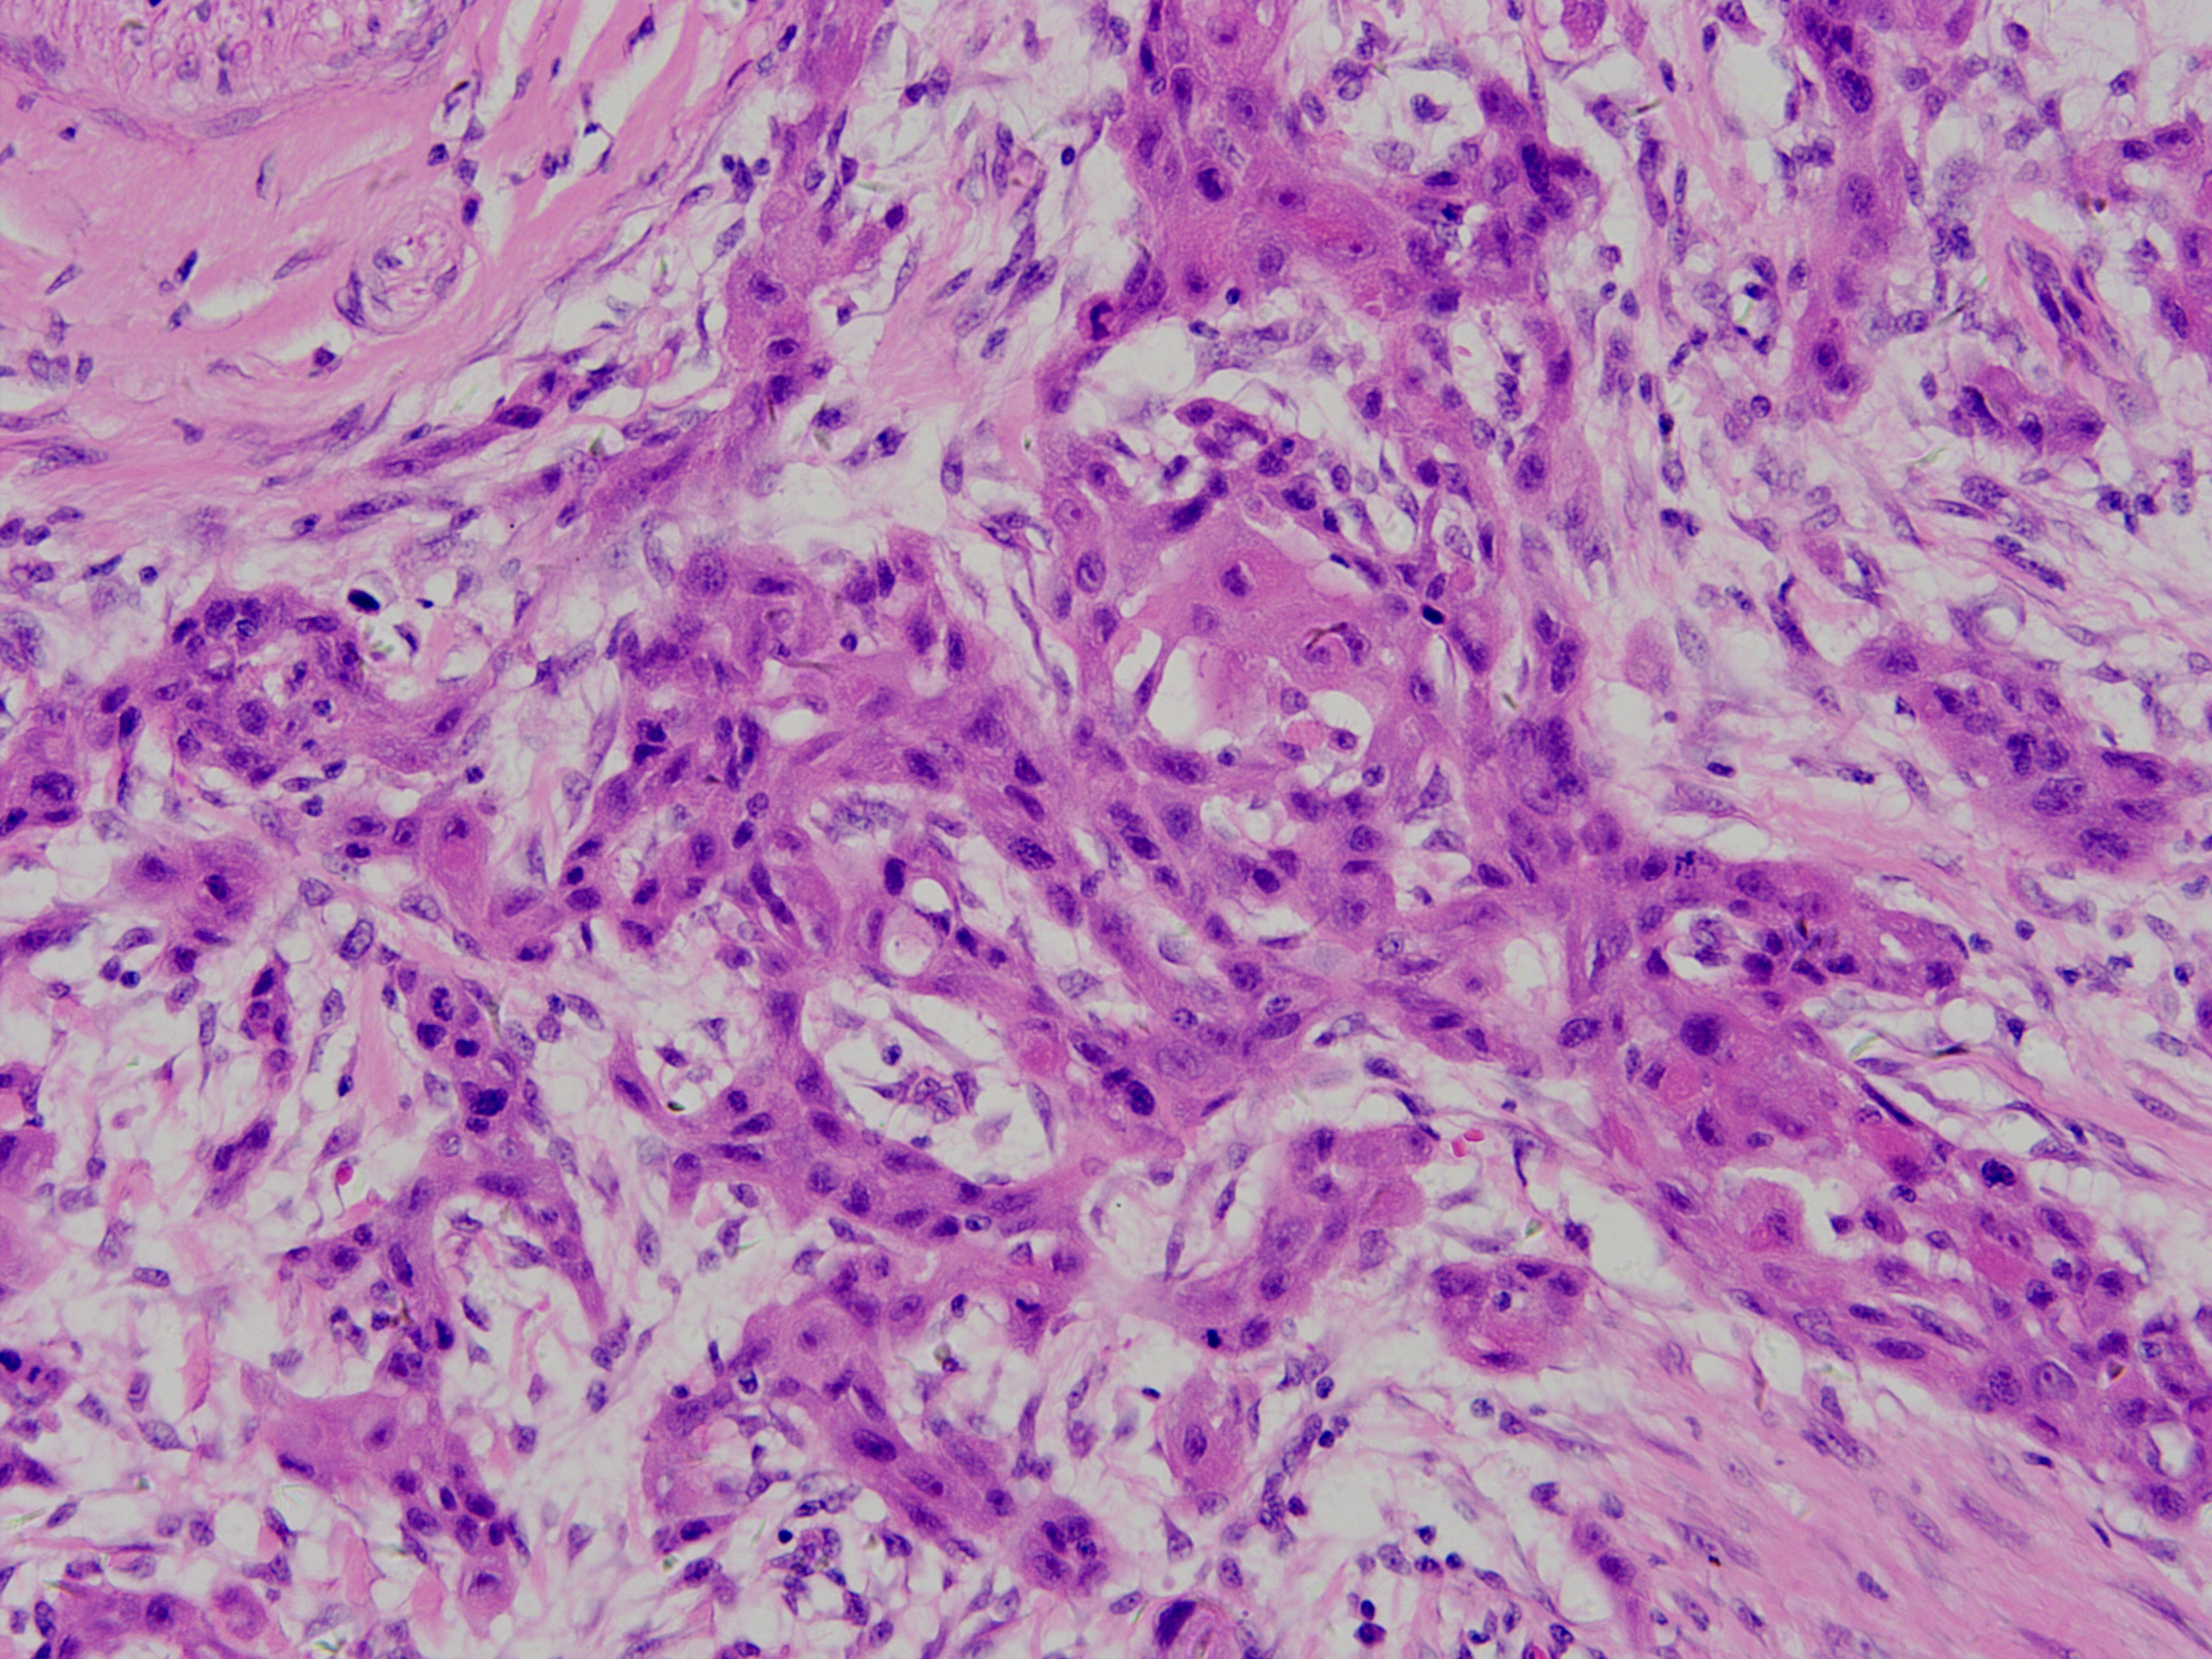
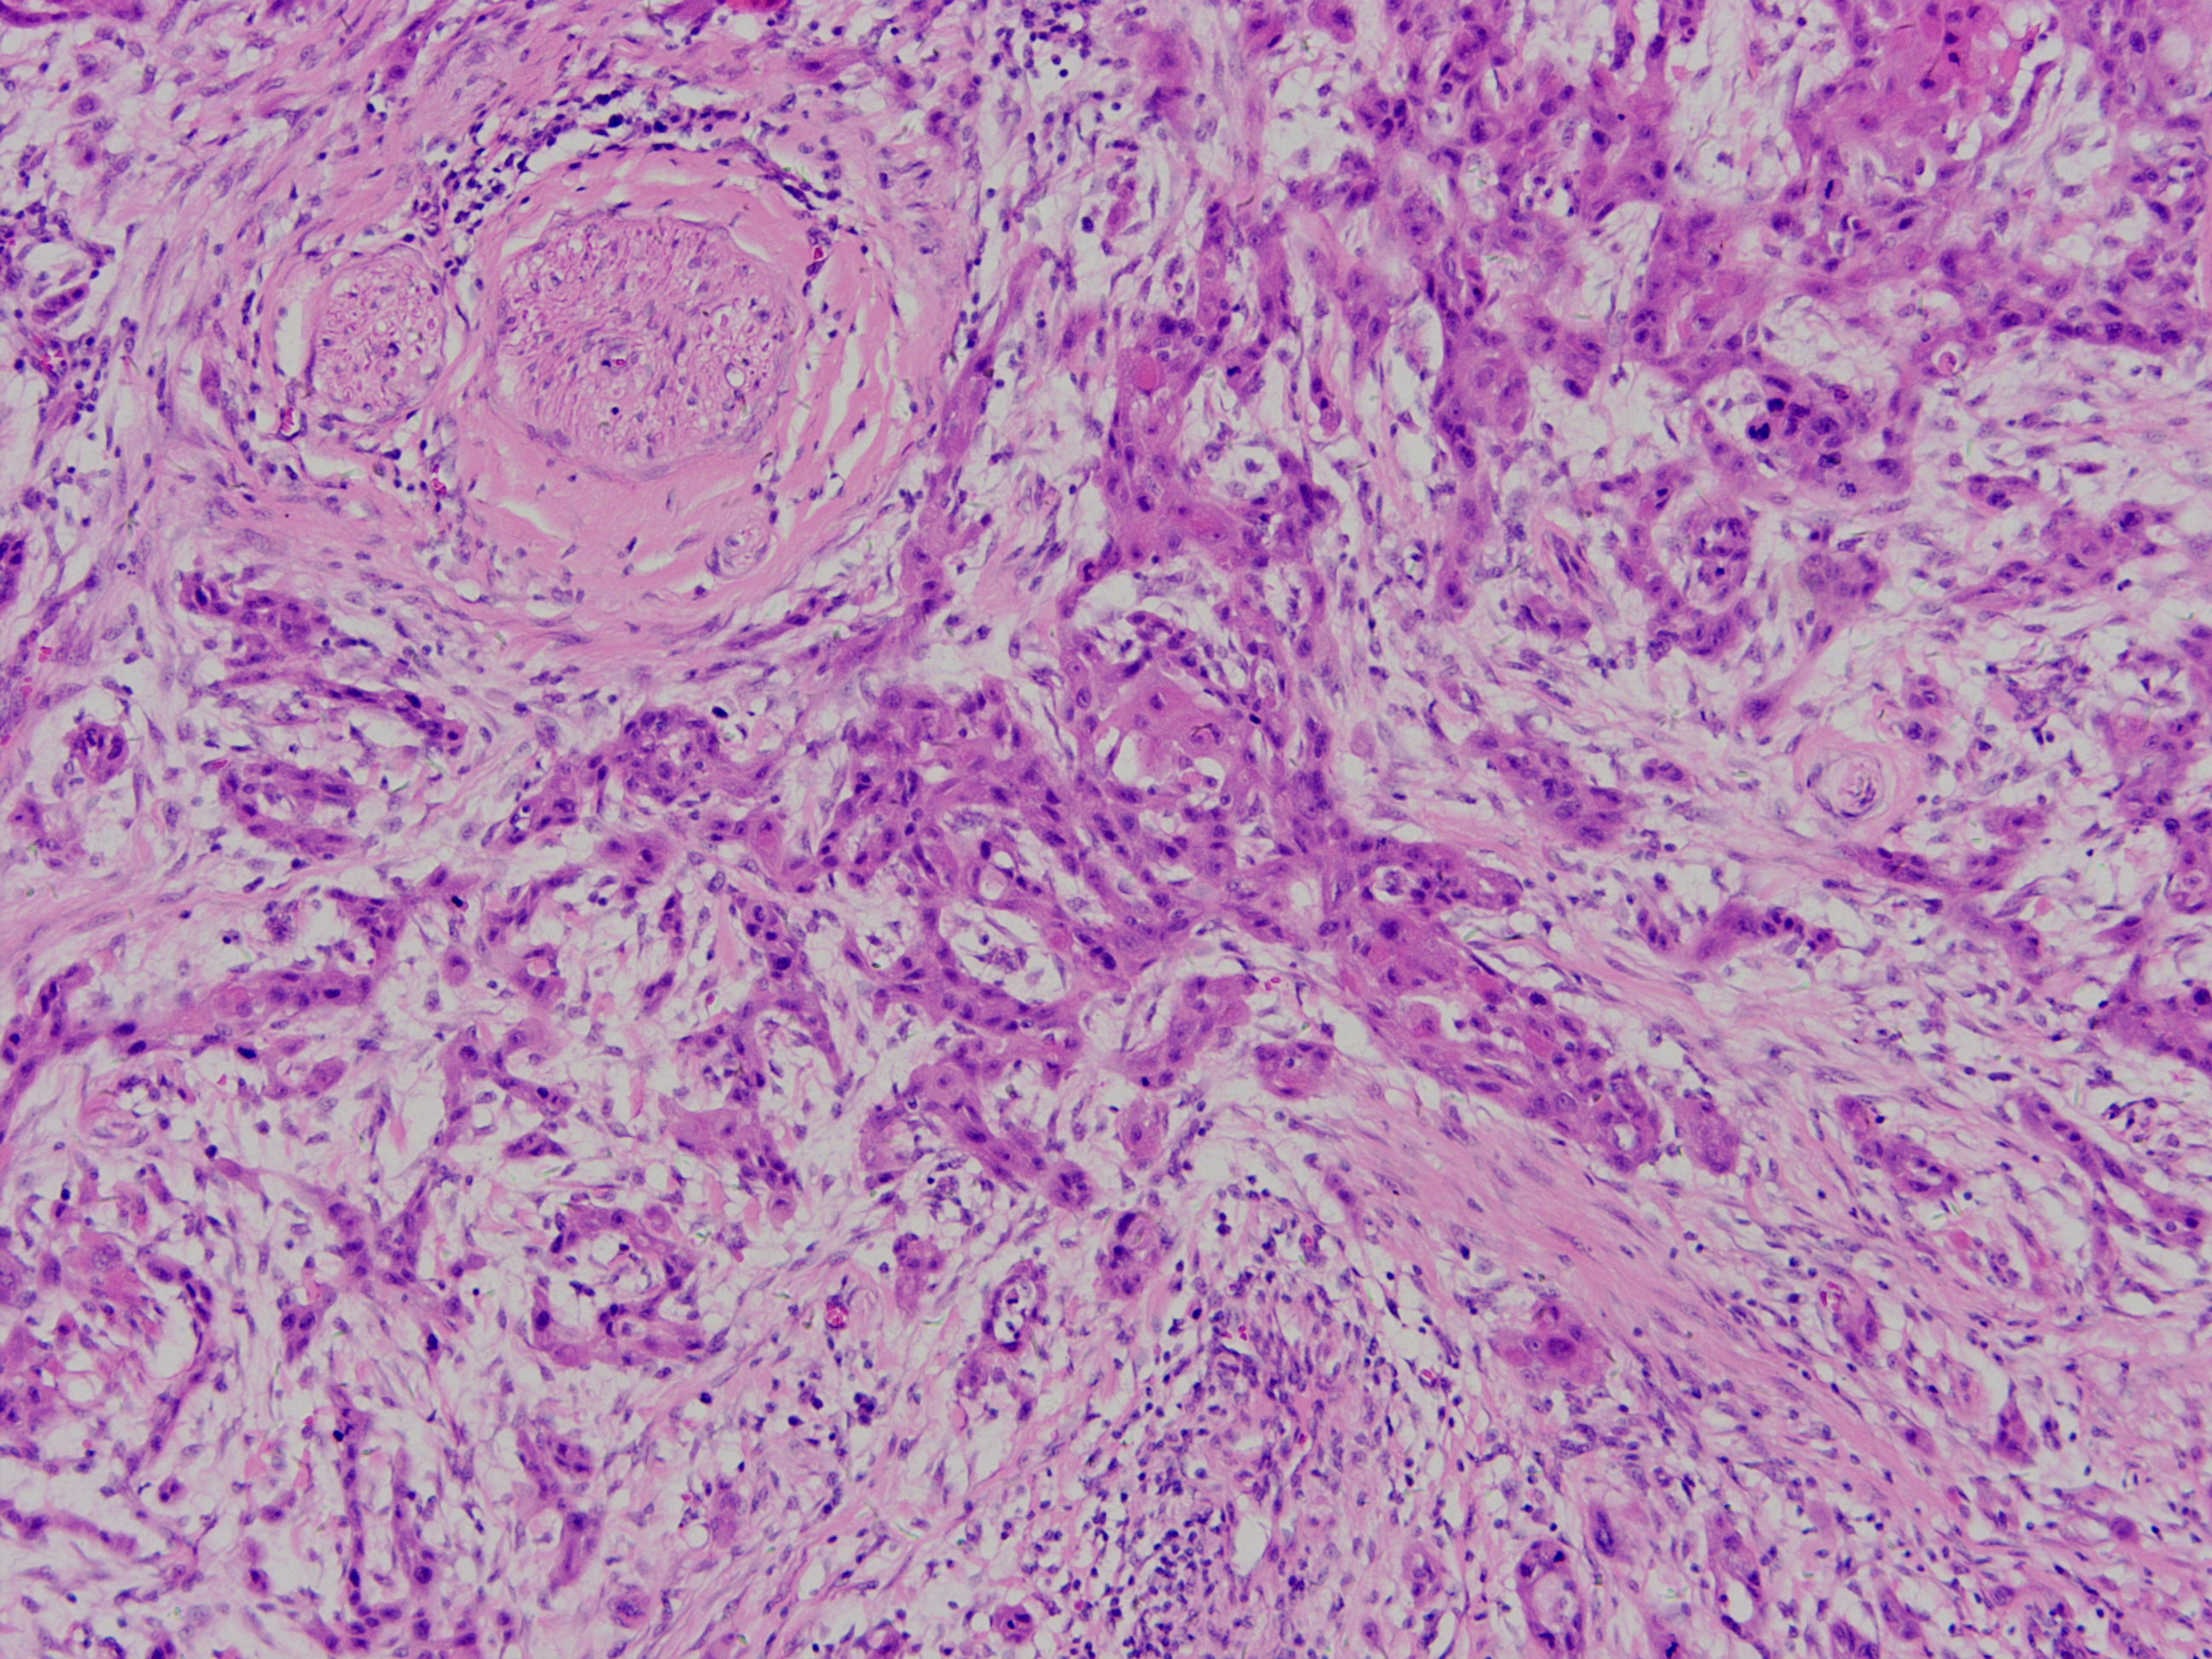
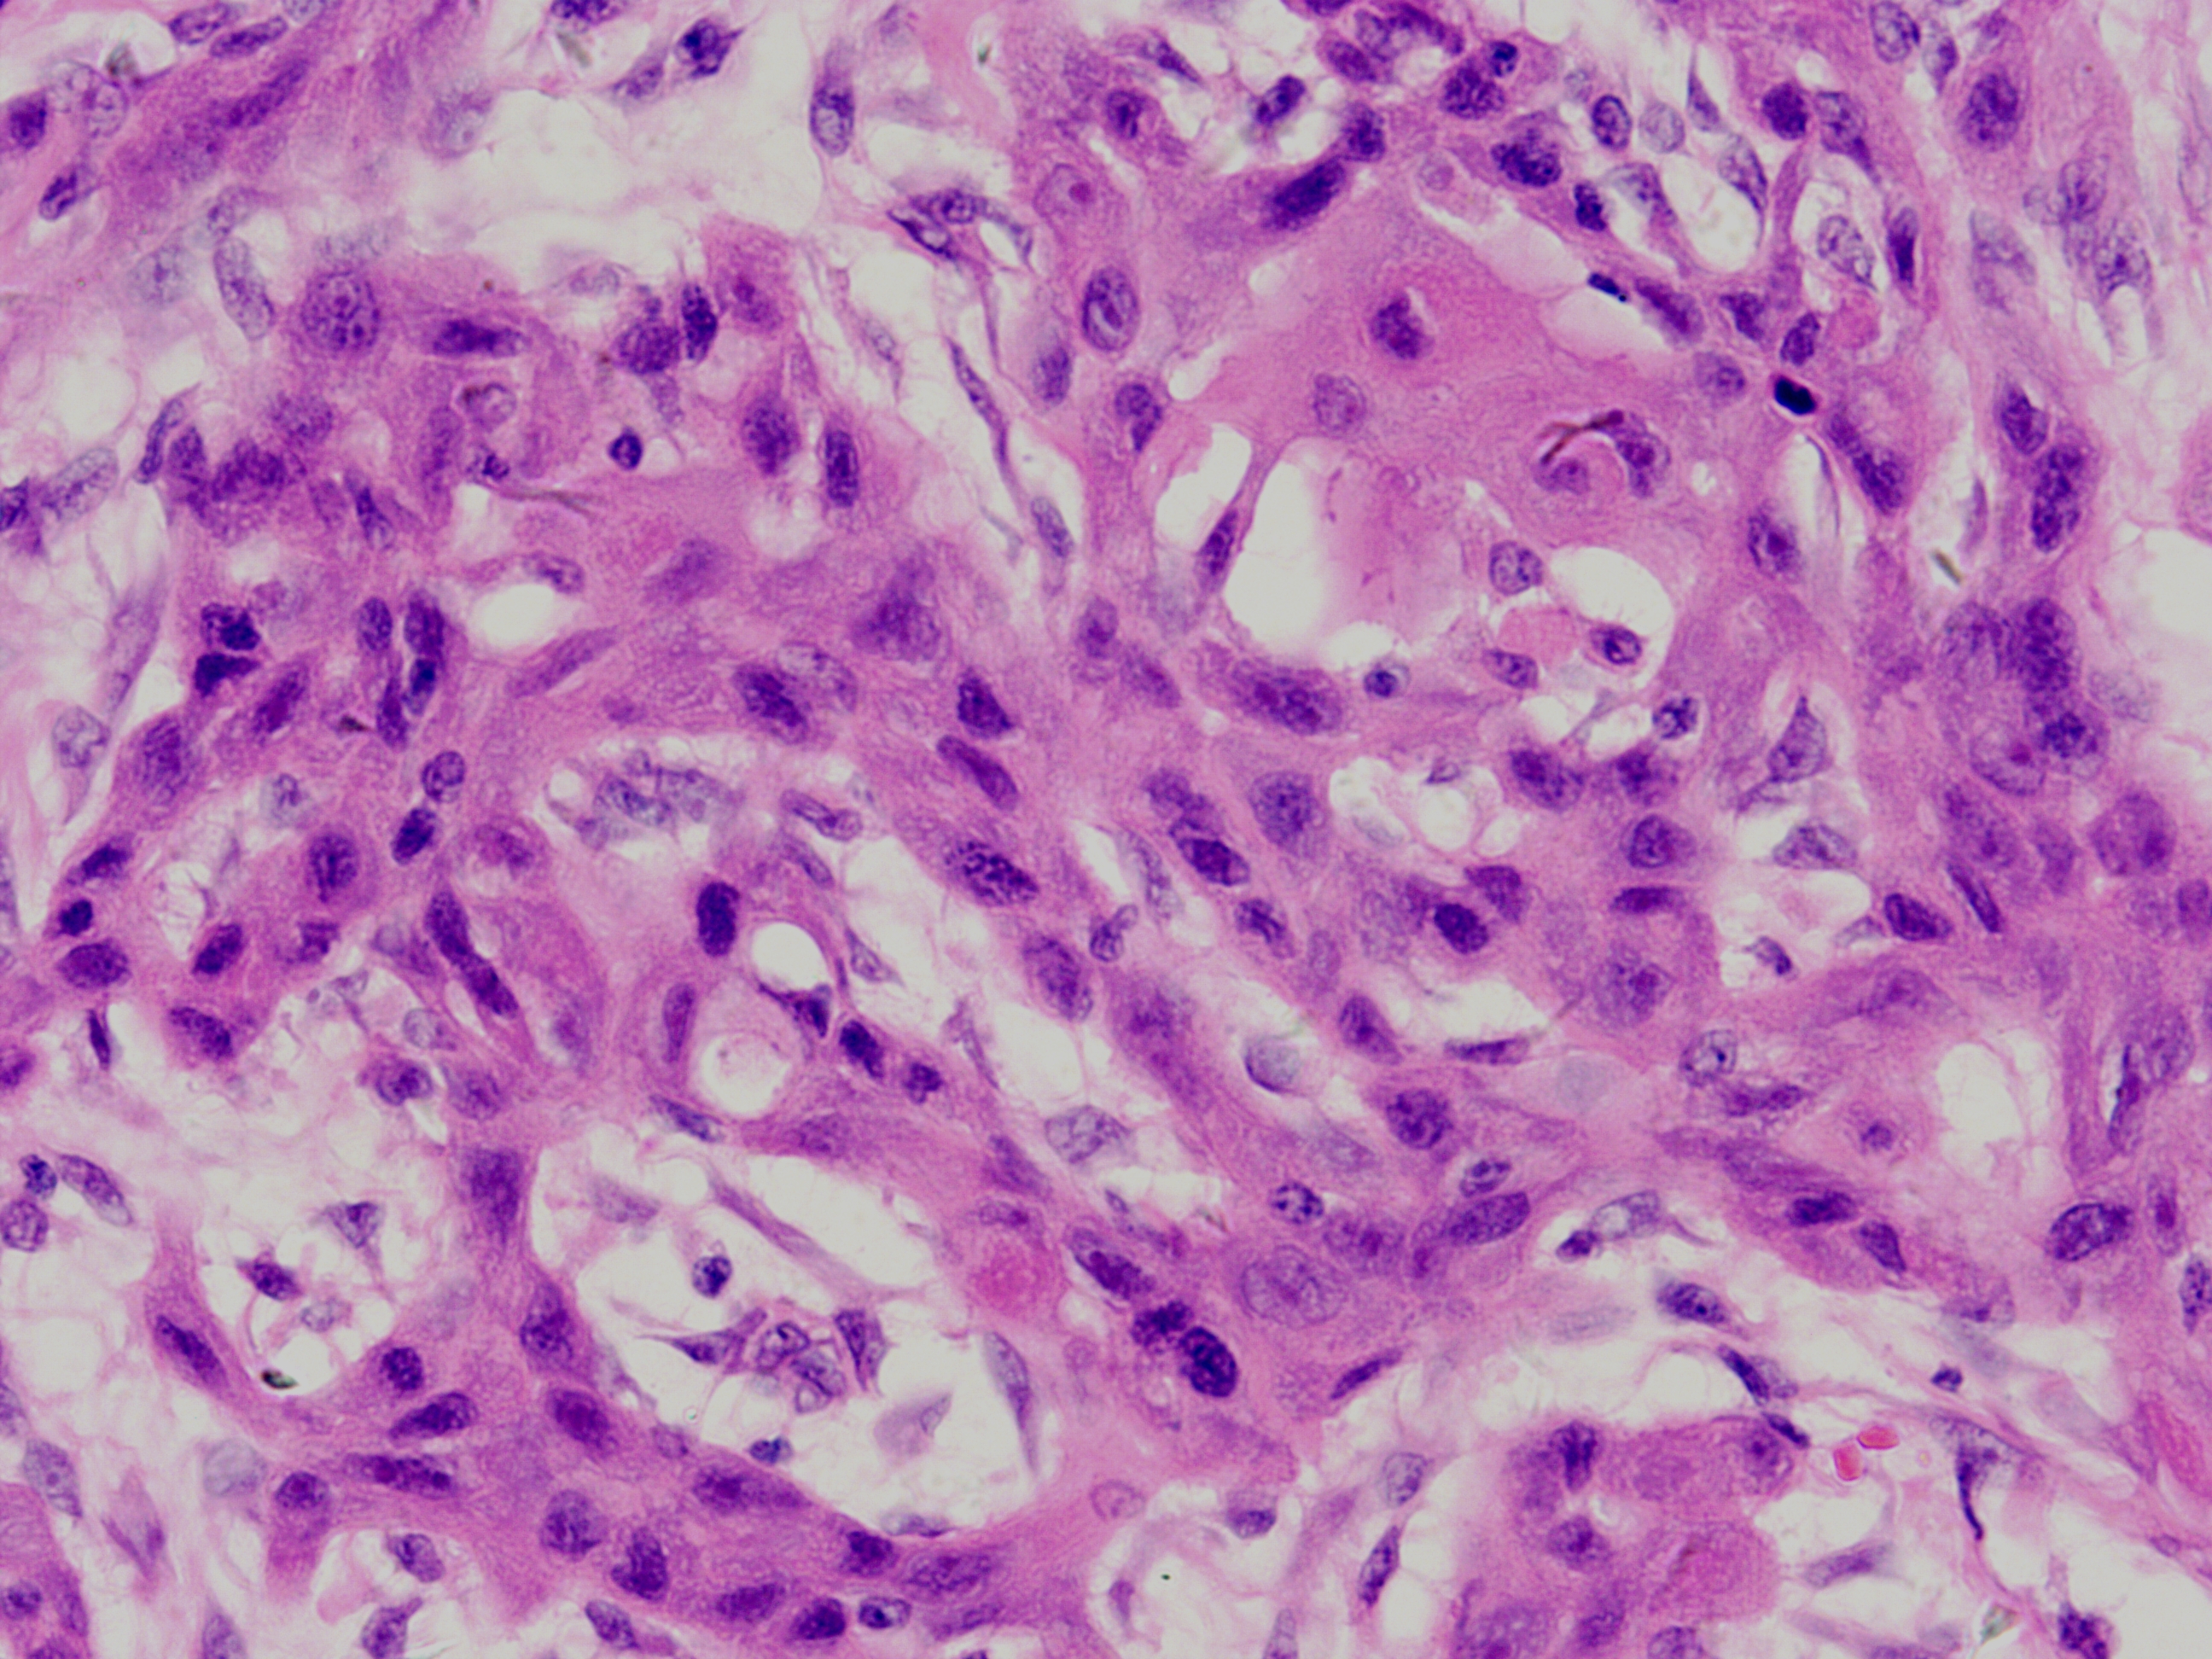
H&E-stained tissue from a patient who had surgery for a lesion of the tongue. The photos show the core of the tumor.
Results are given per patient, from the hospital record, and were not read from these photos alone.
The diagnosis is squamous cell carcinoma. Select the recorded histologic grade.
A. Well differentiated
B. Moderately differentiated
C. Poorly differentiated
Moderately differentiated (option B).
No evidence of perineural invasion (PNI), intravascular tumor emboli or metastasis to head and neck lymph nodes is recorded. The resection margin was recorded as negative.